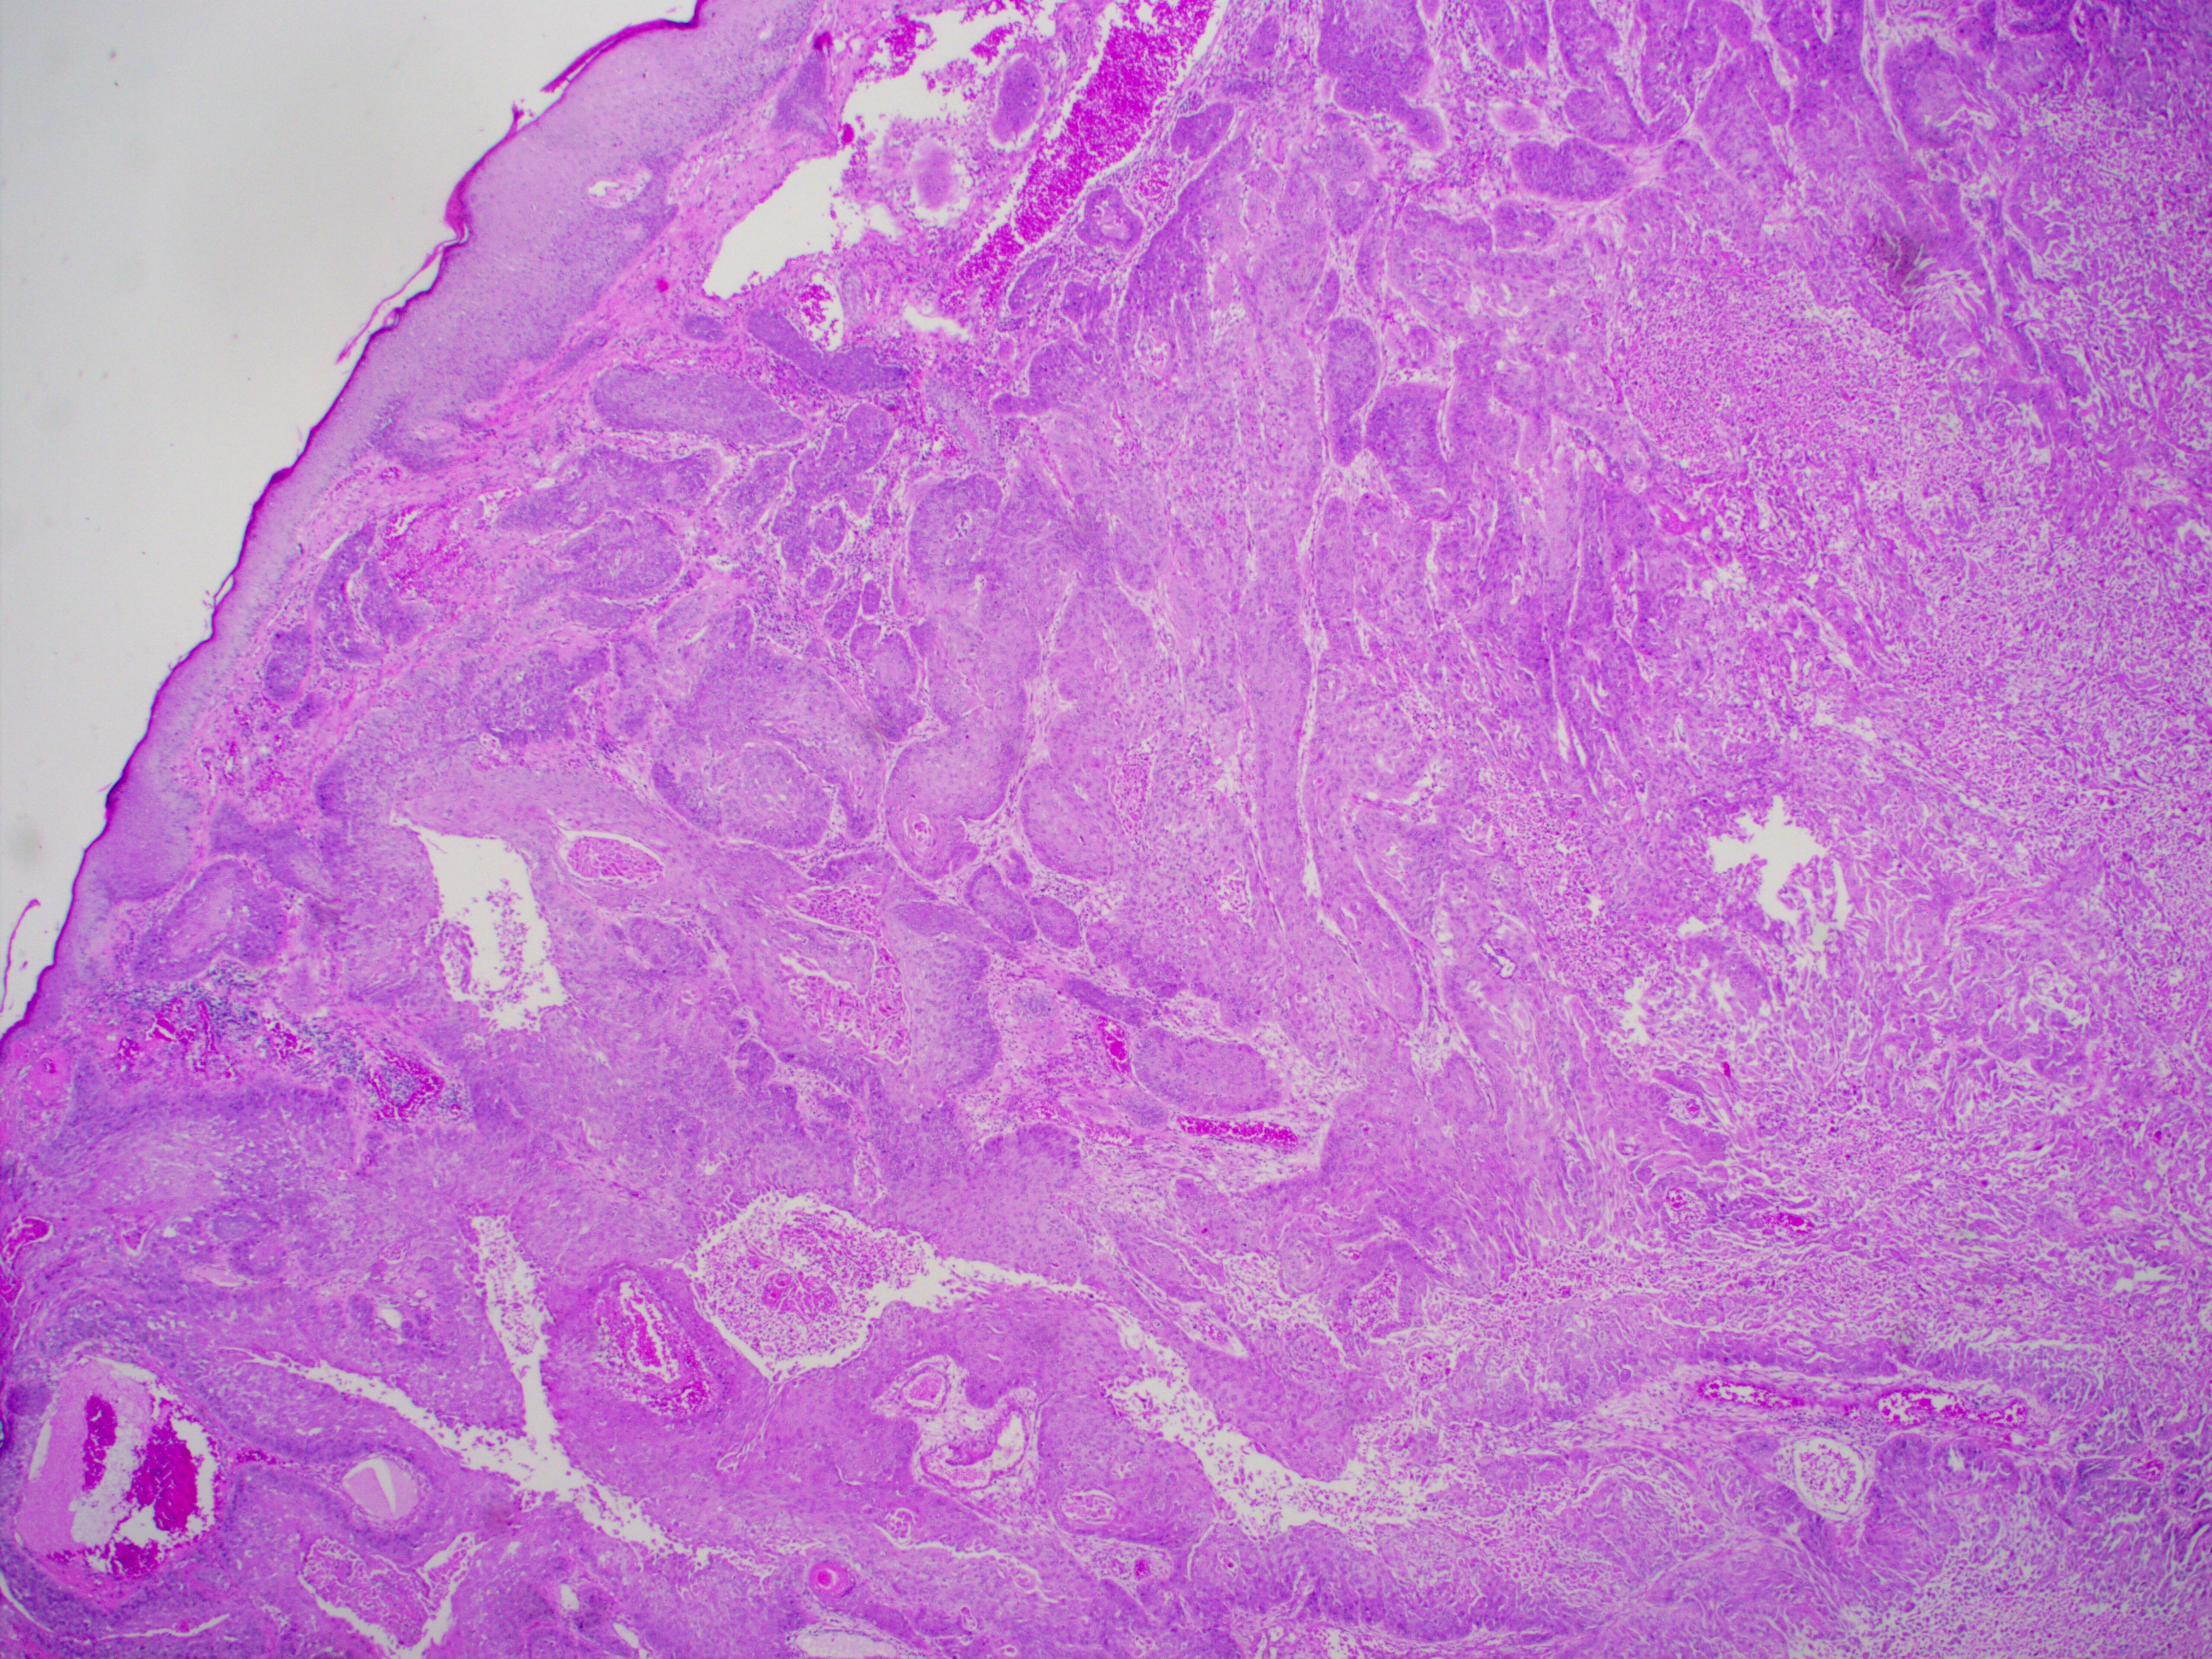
View 1: 2x objective.
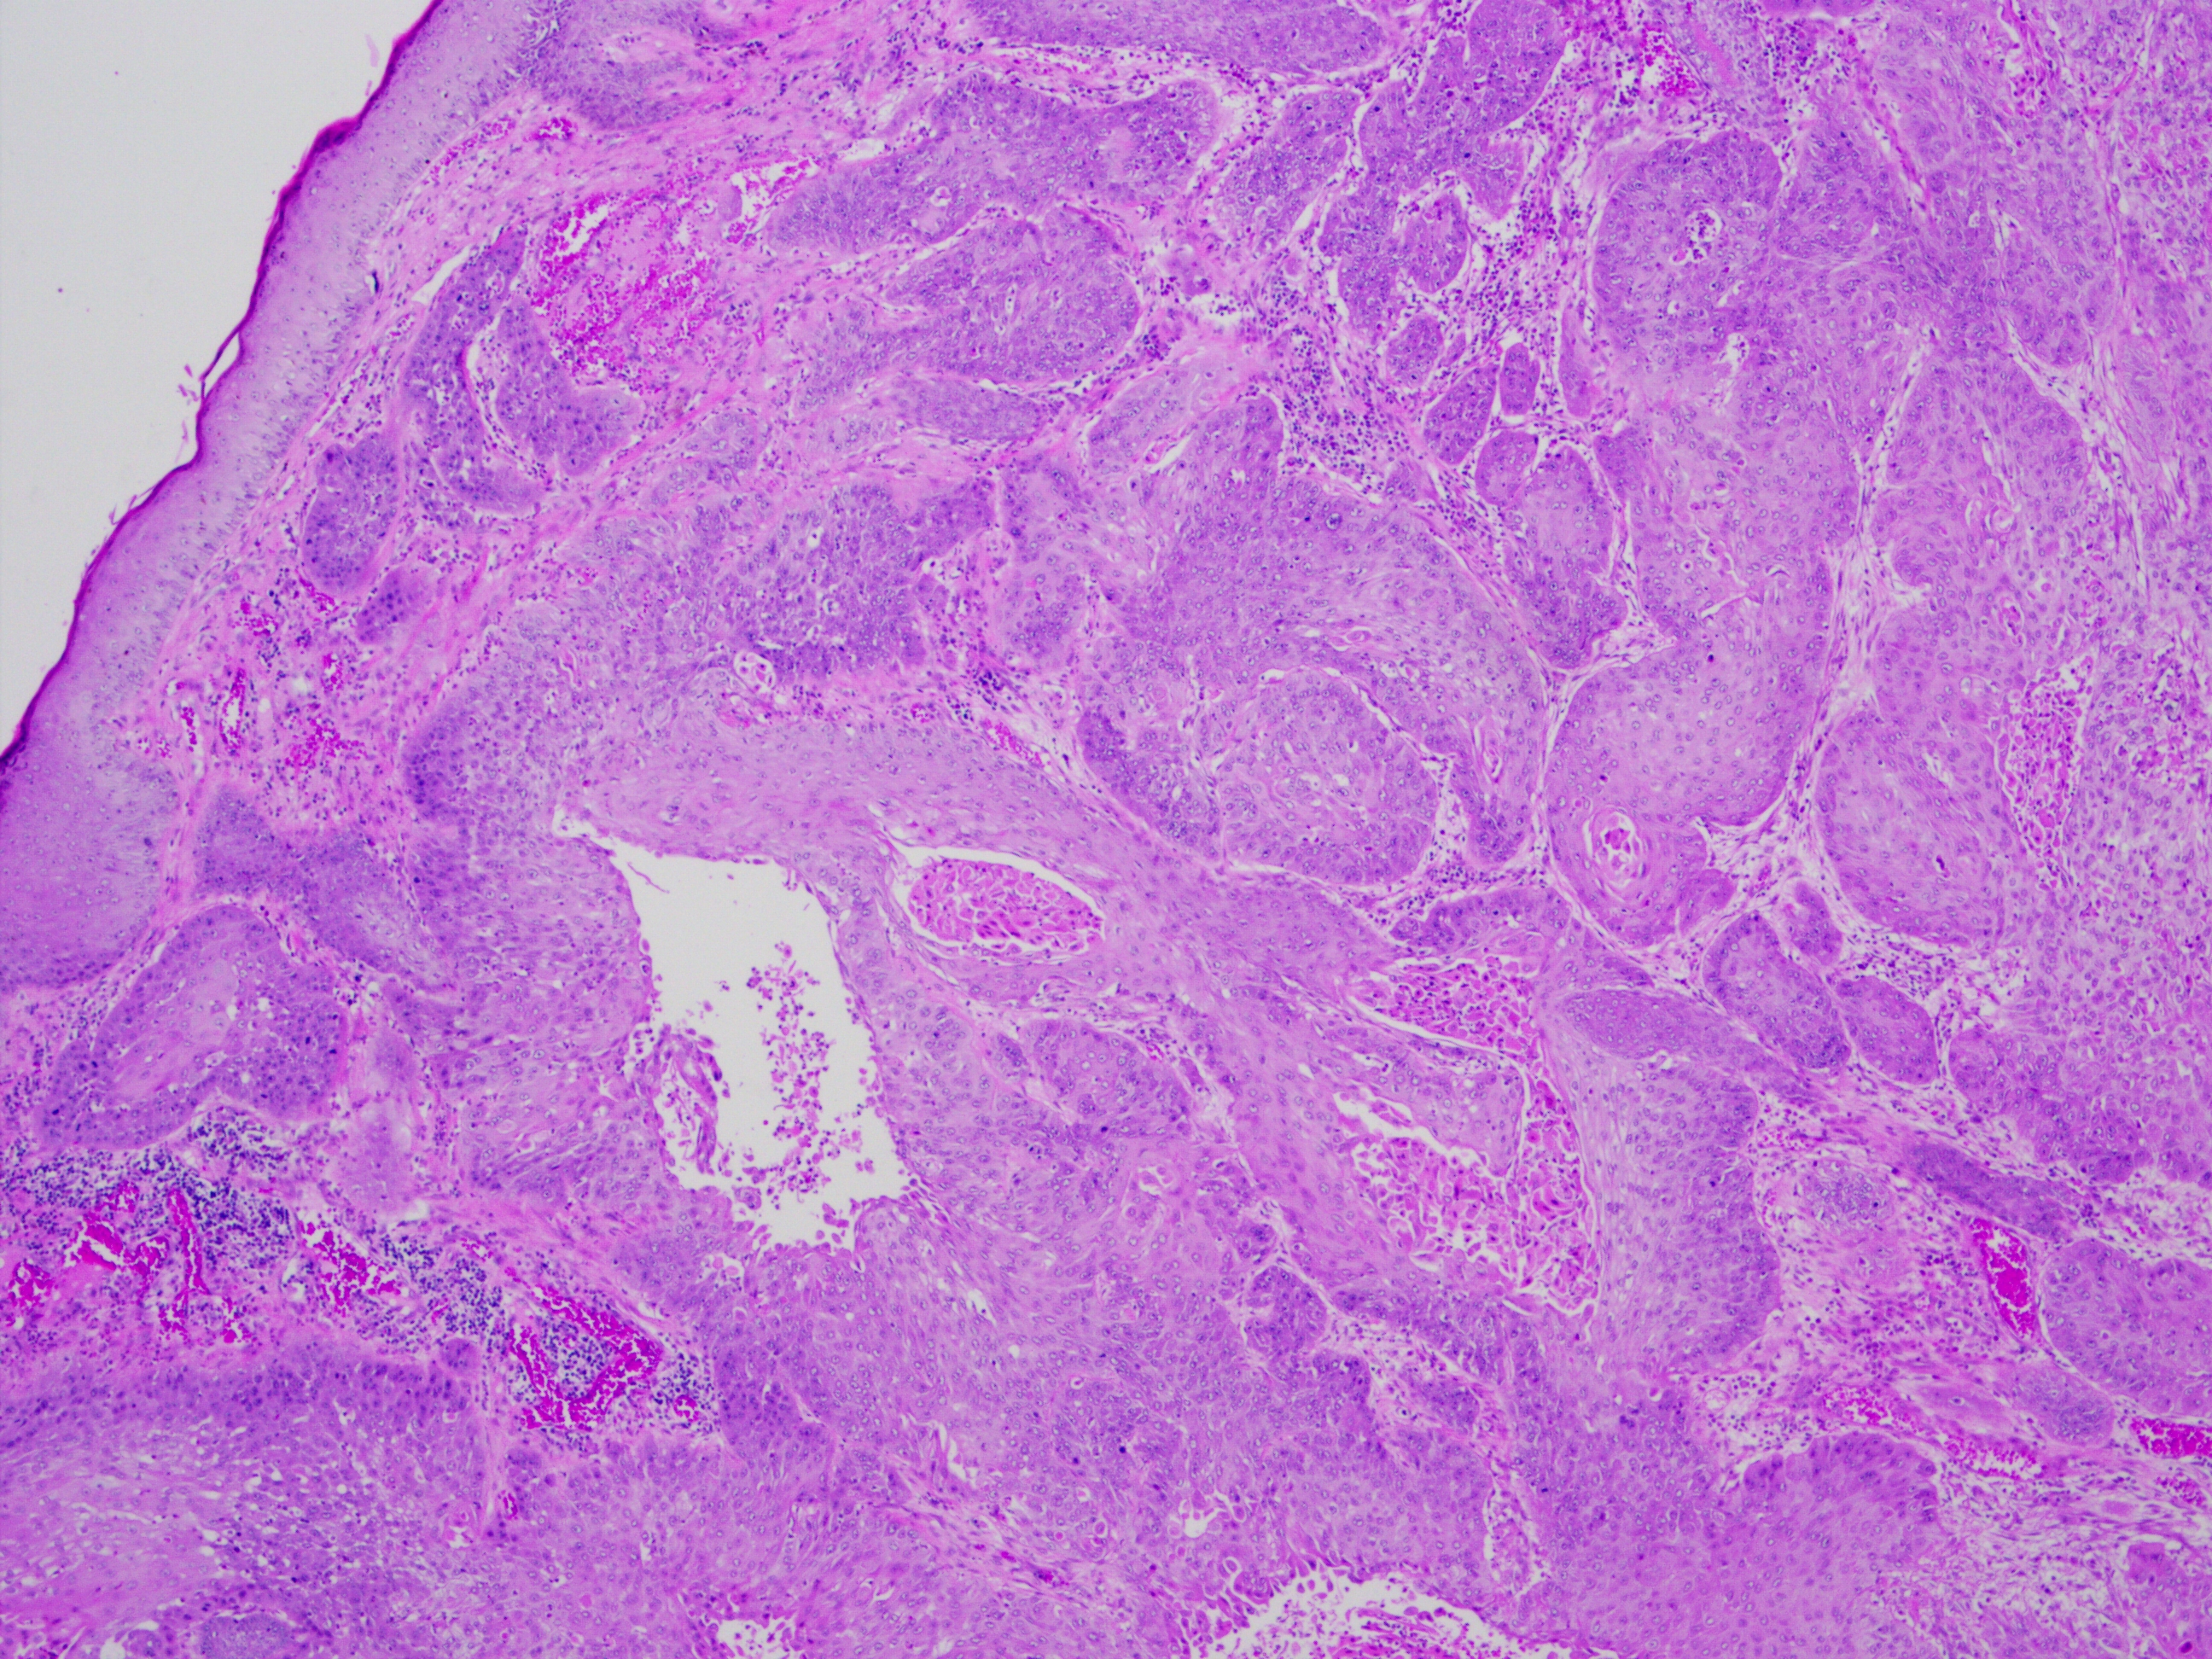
View 2: 4x objective.
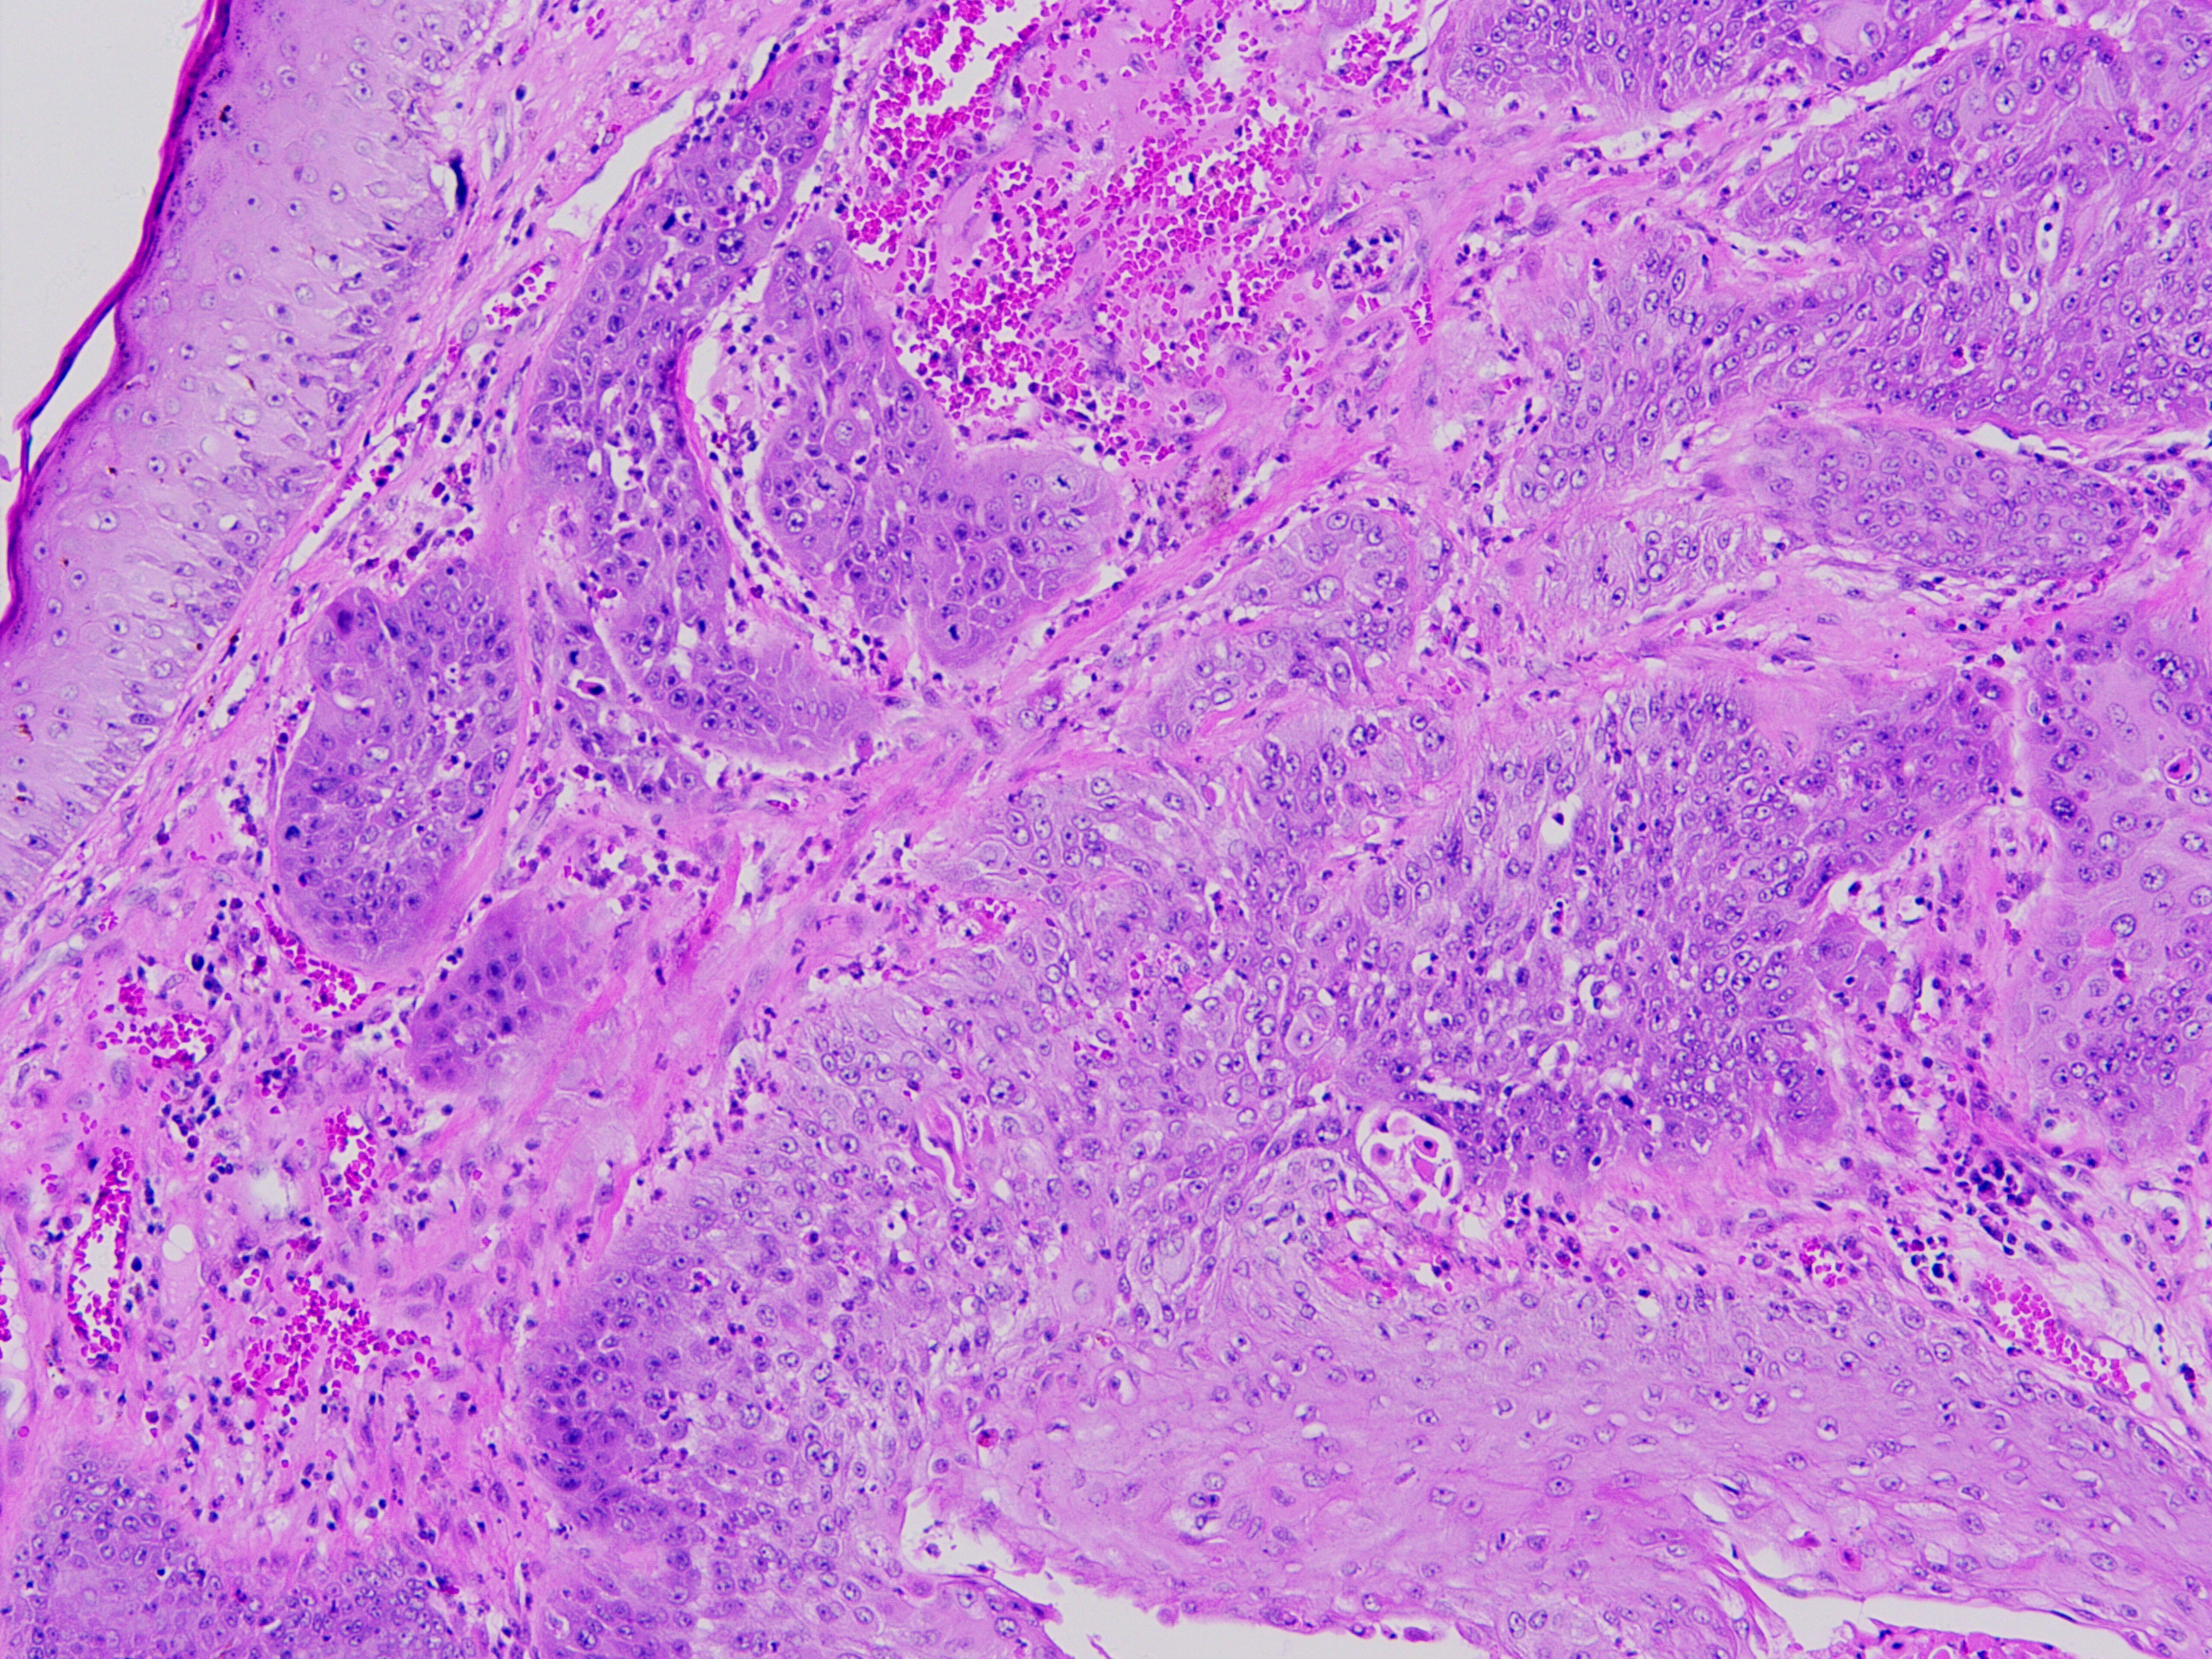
View 3: 10x objective.
Paraffin section from the inner cheek, H&E: three microscope photos from the tumor.
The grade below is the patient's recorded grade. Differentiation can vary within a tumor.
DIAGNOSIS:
Squamous cell carcinoma, moderately differentiated.